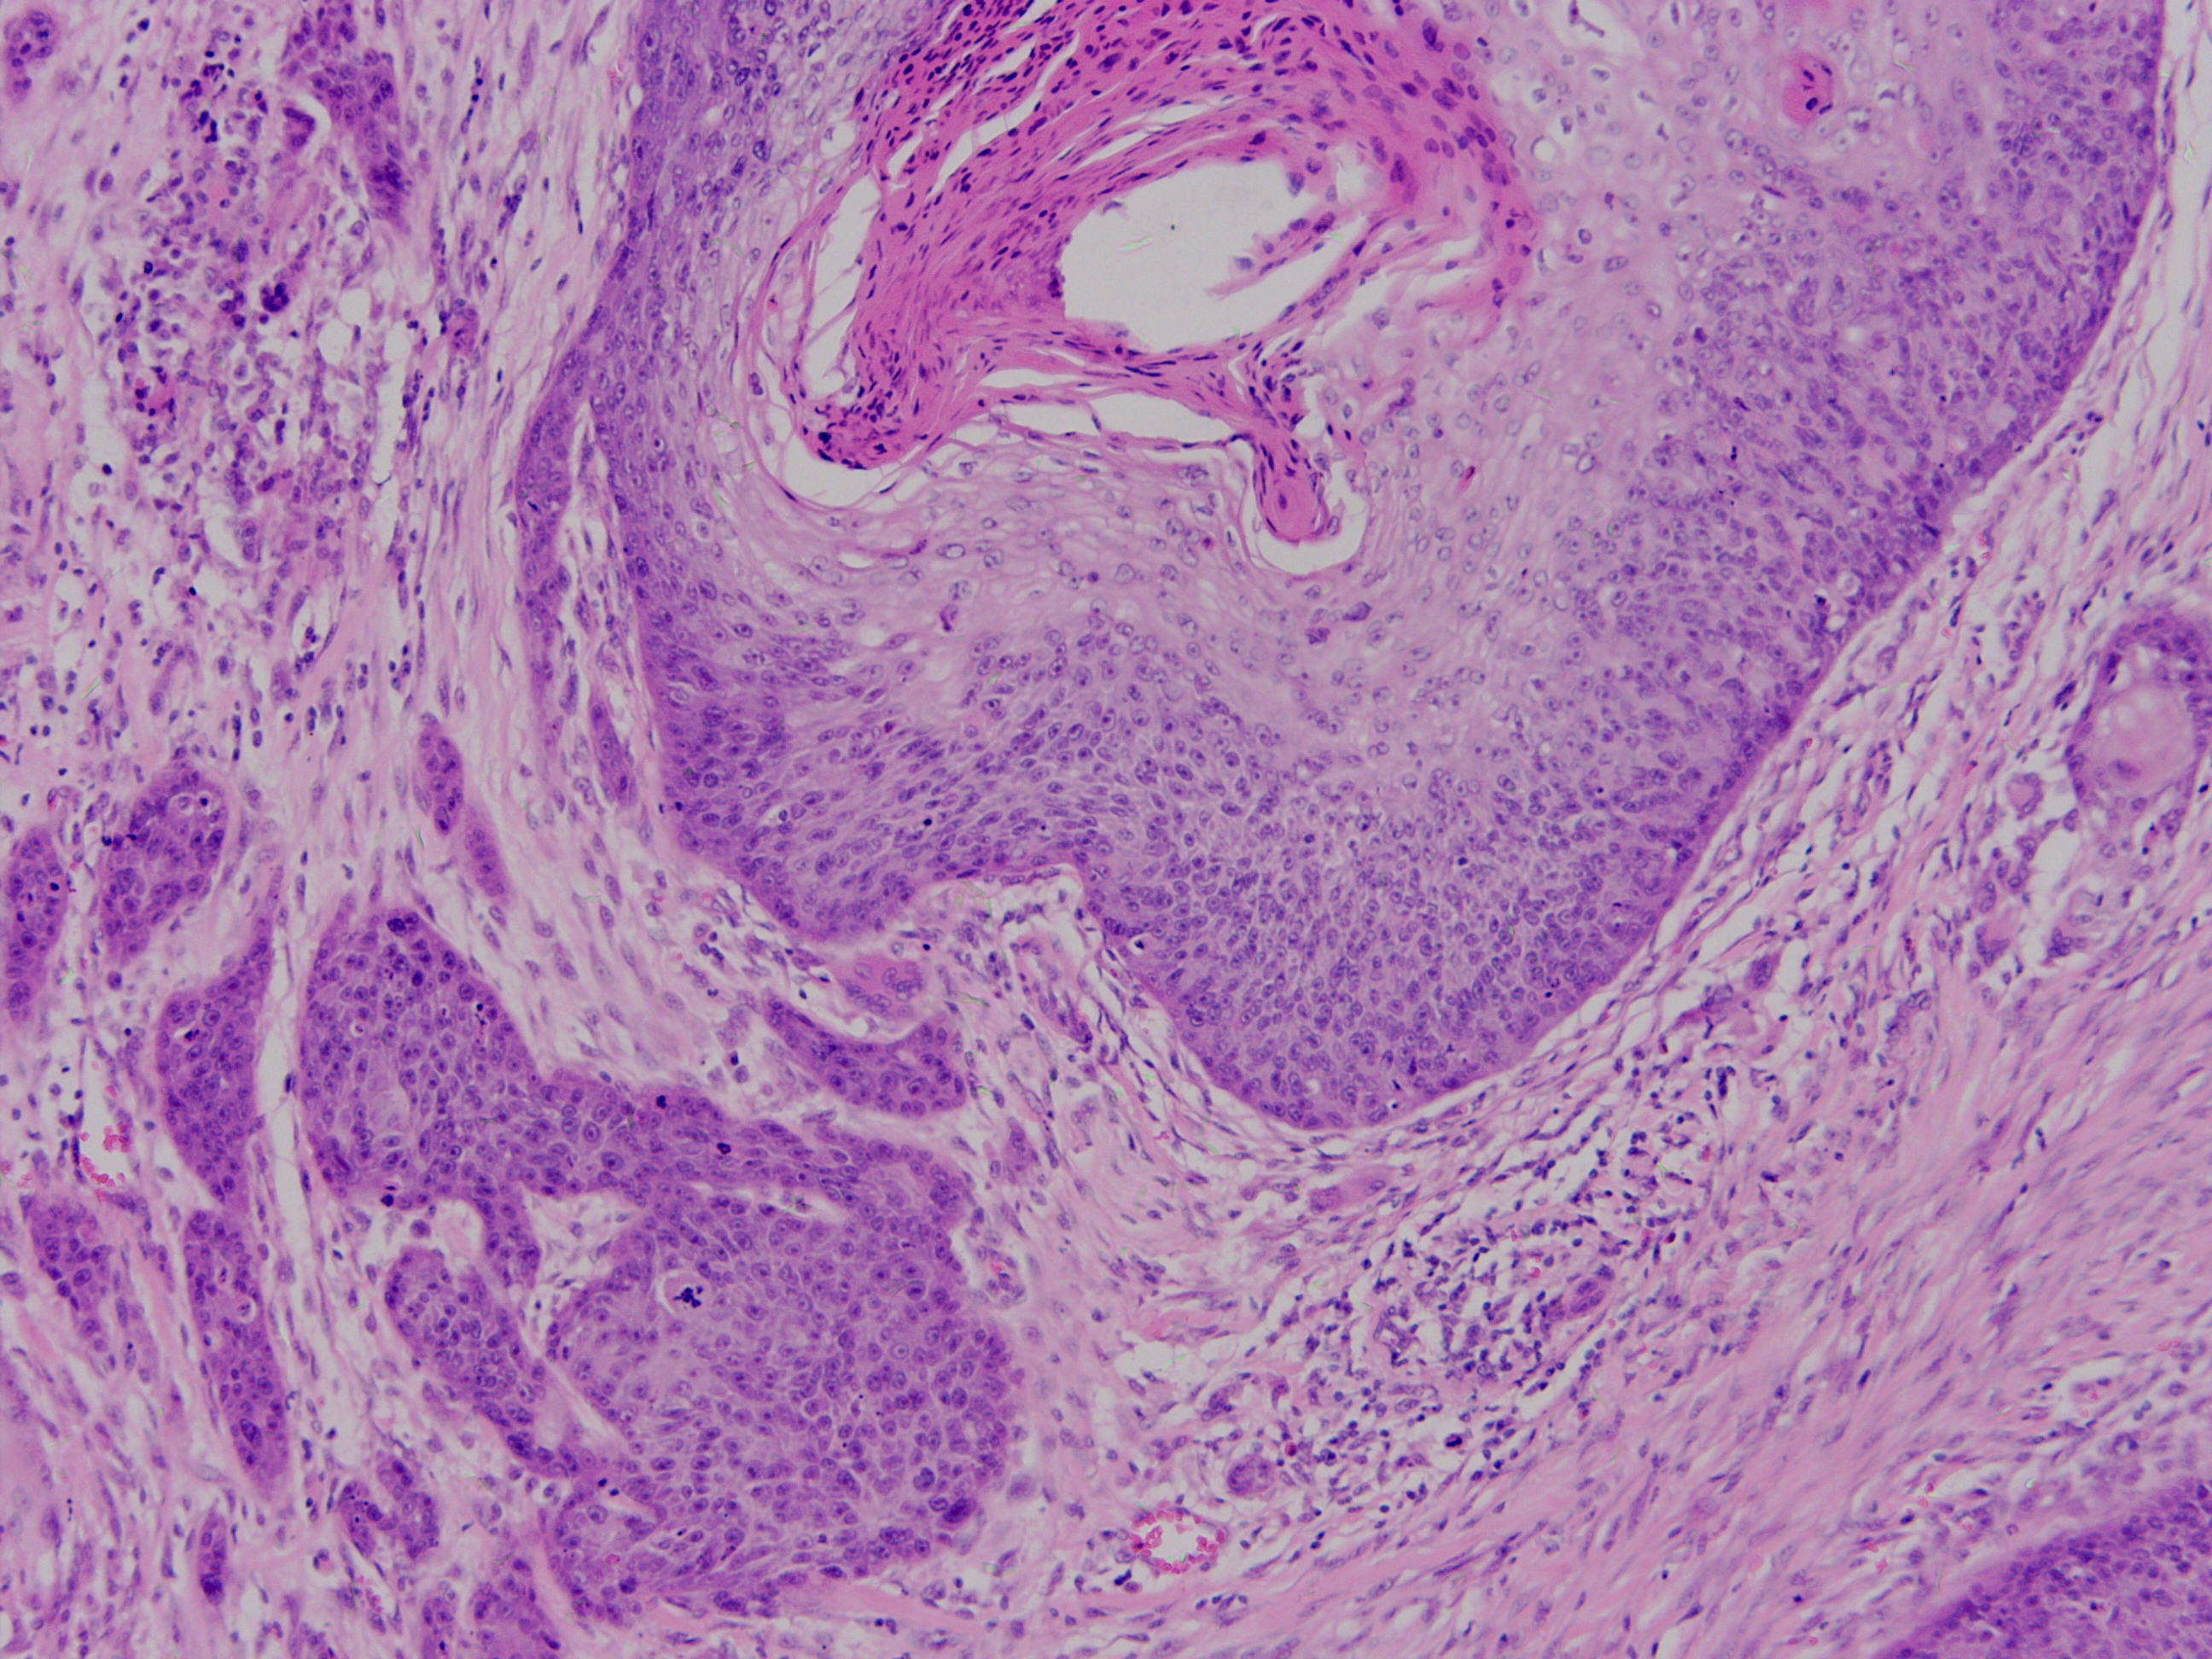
(H&E, 10× objective)
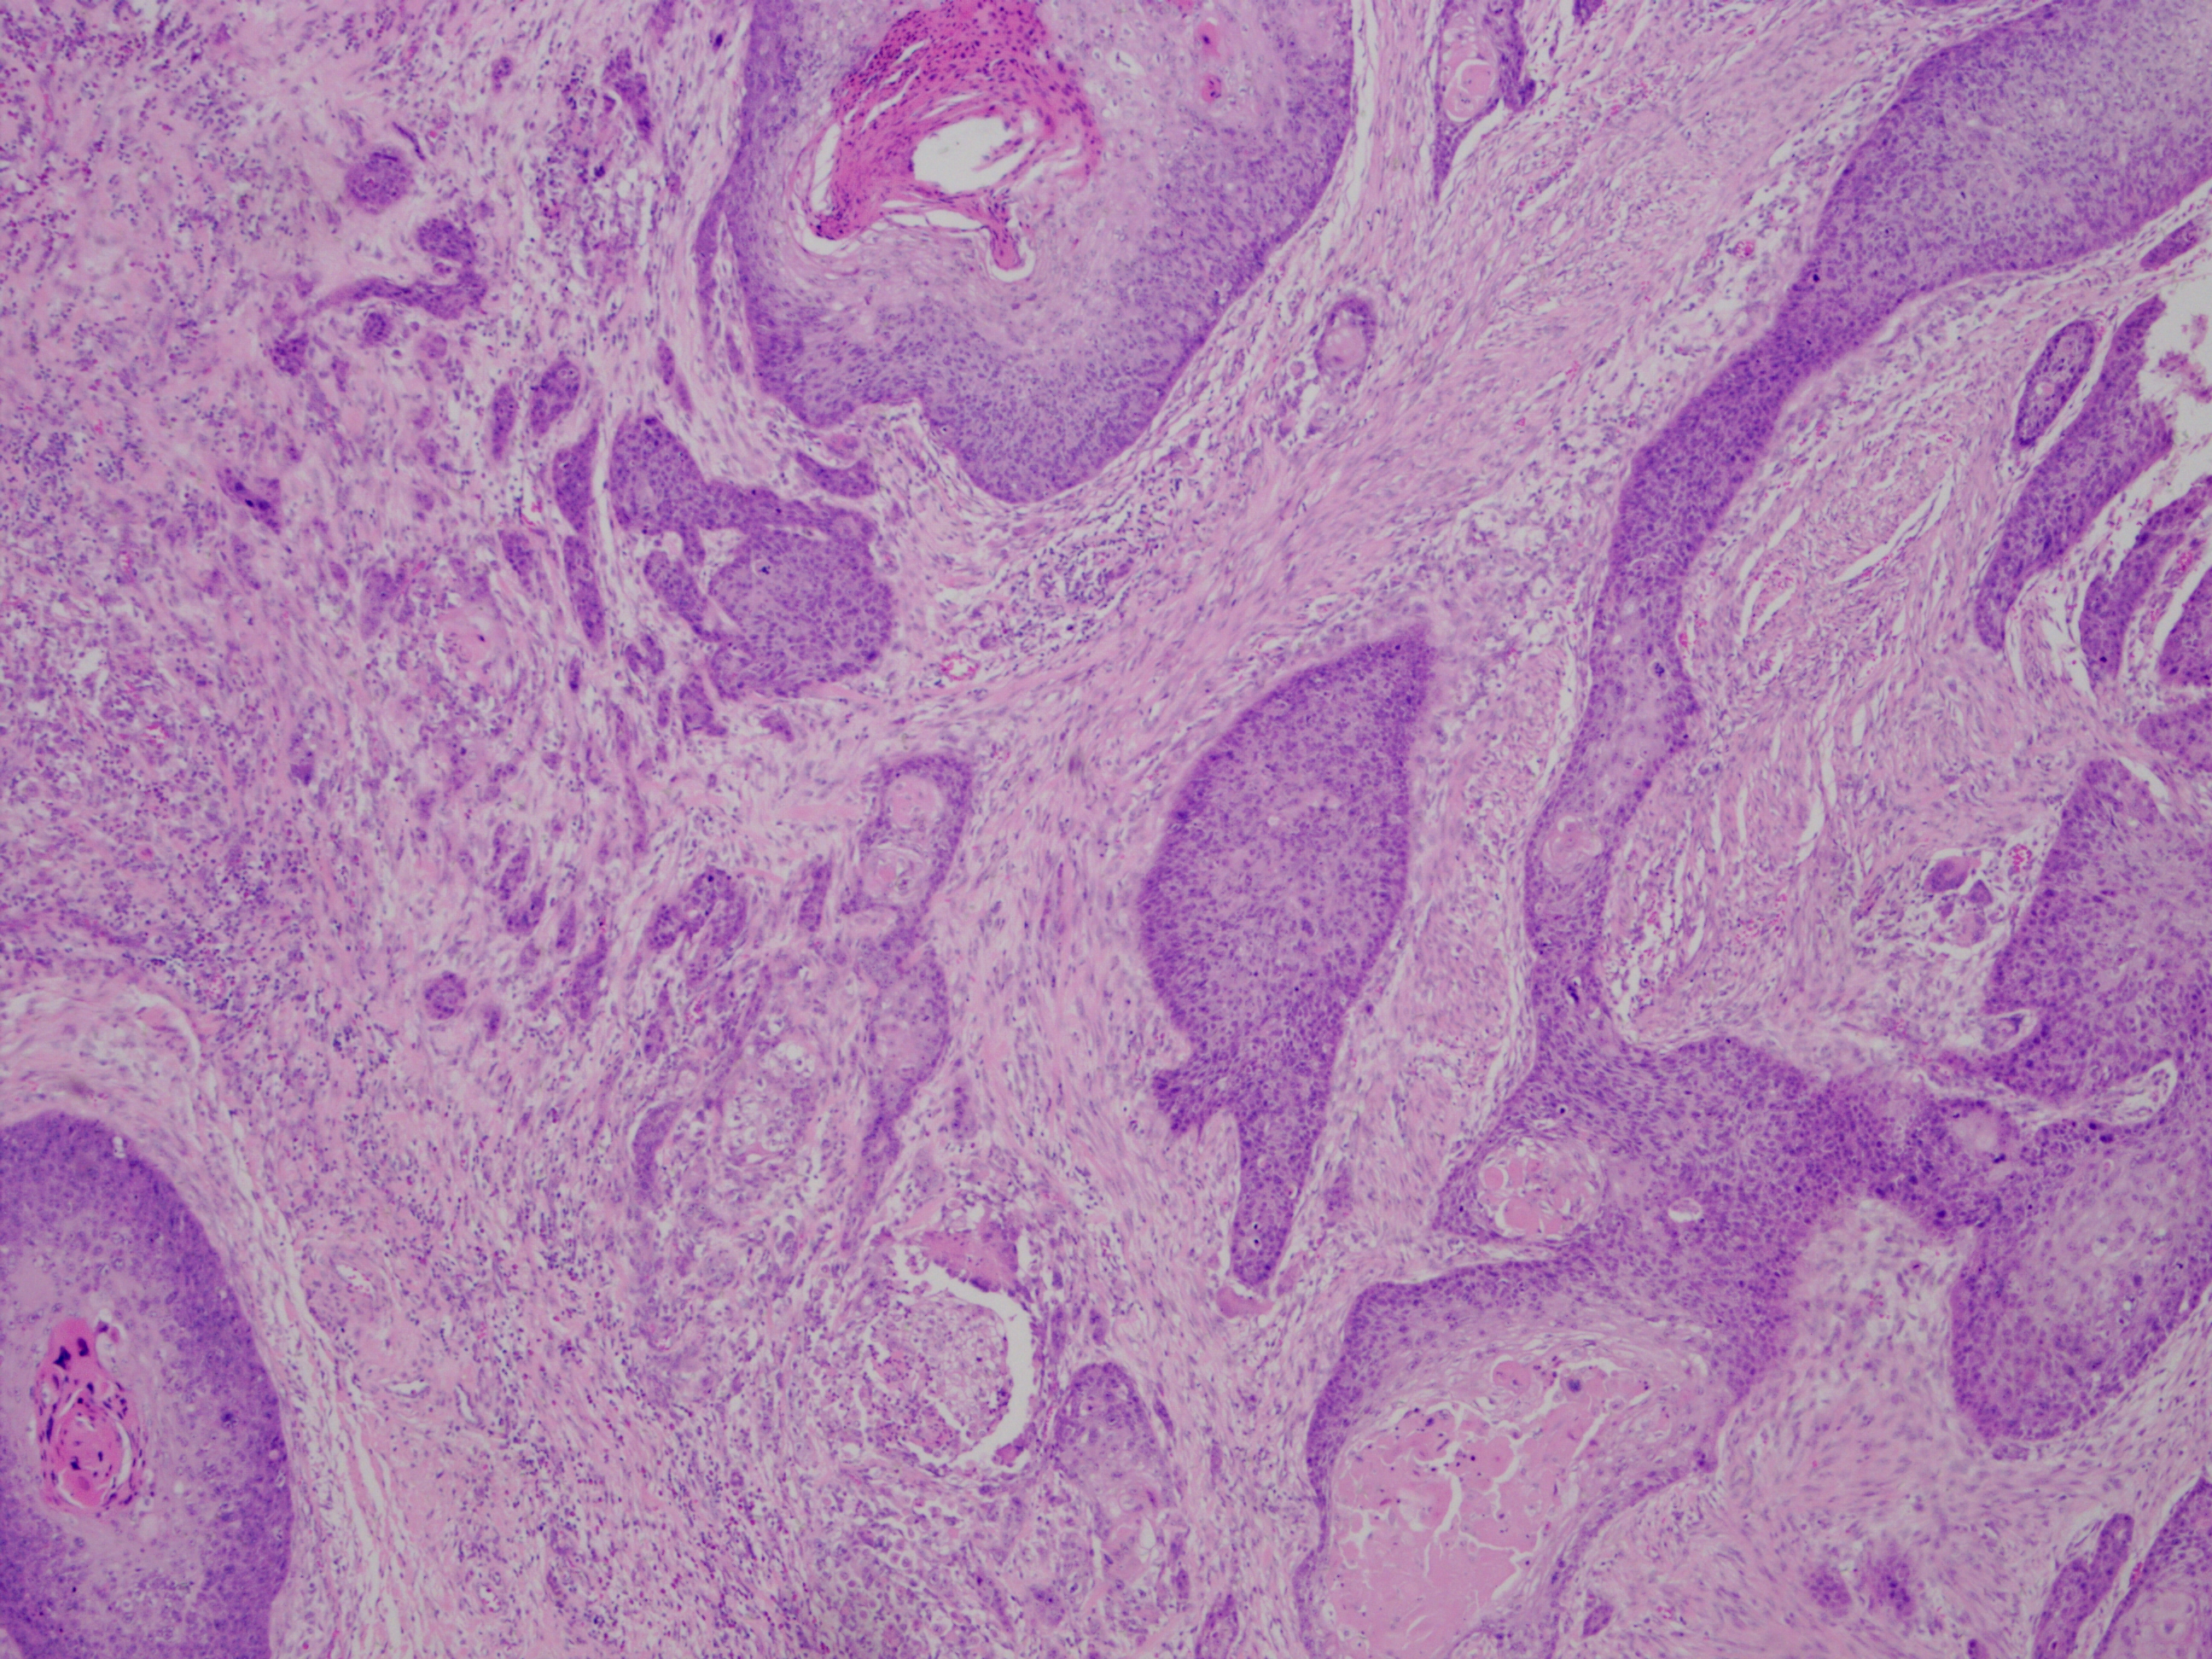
(H&E, 4× objective)
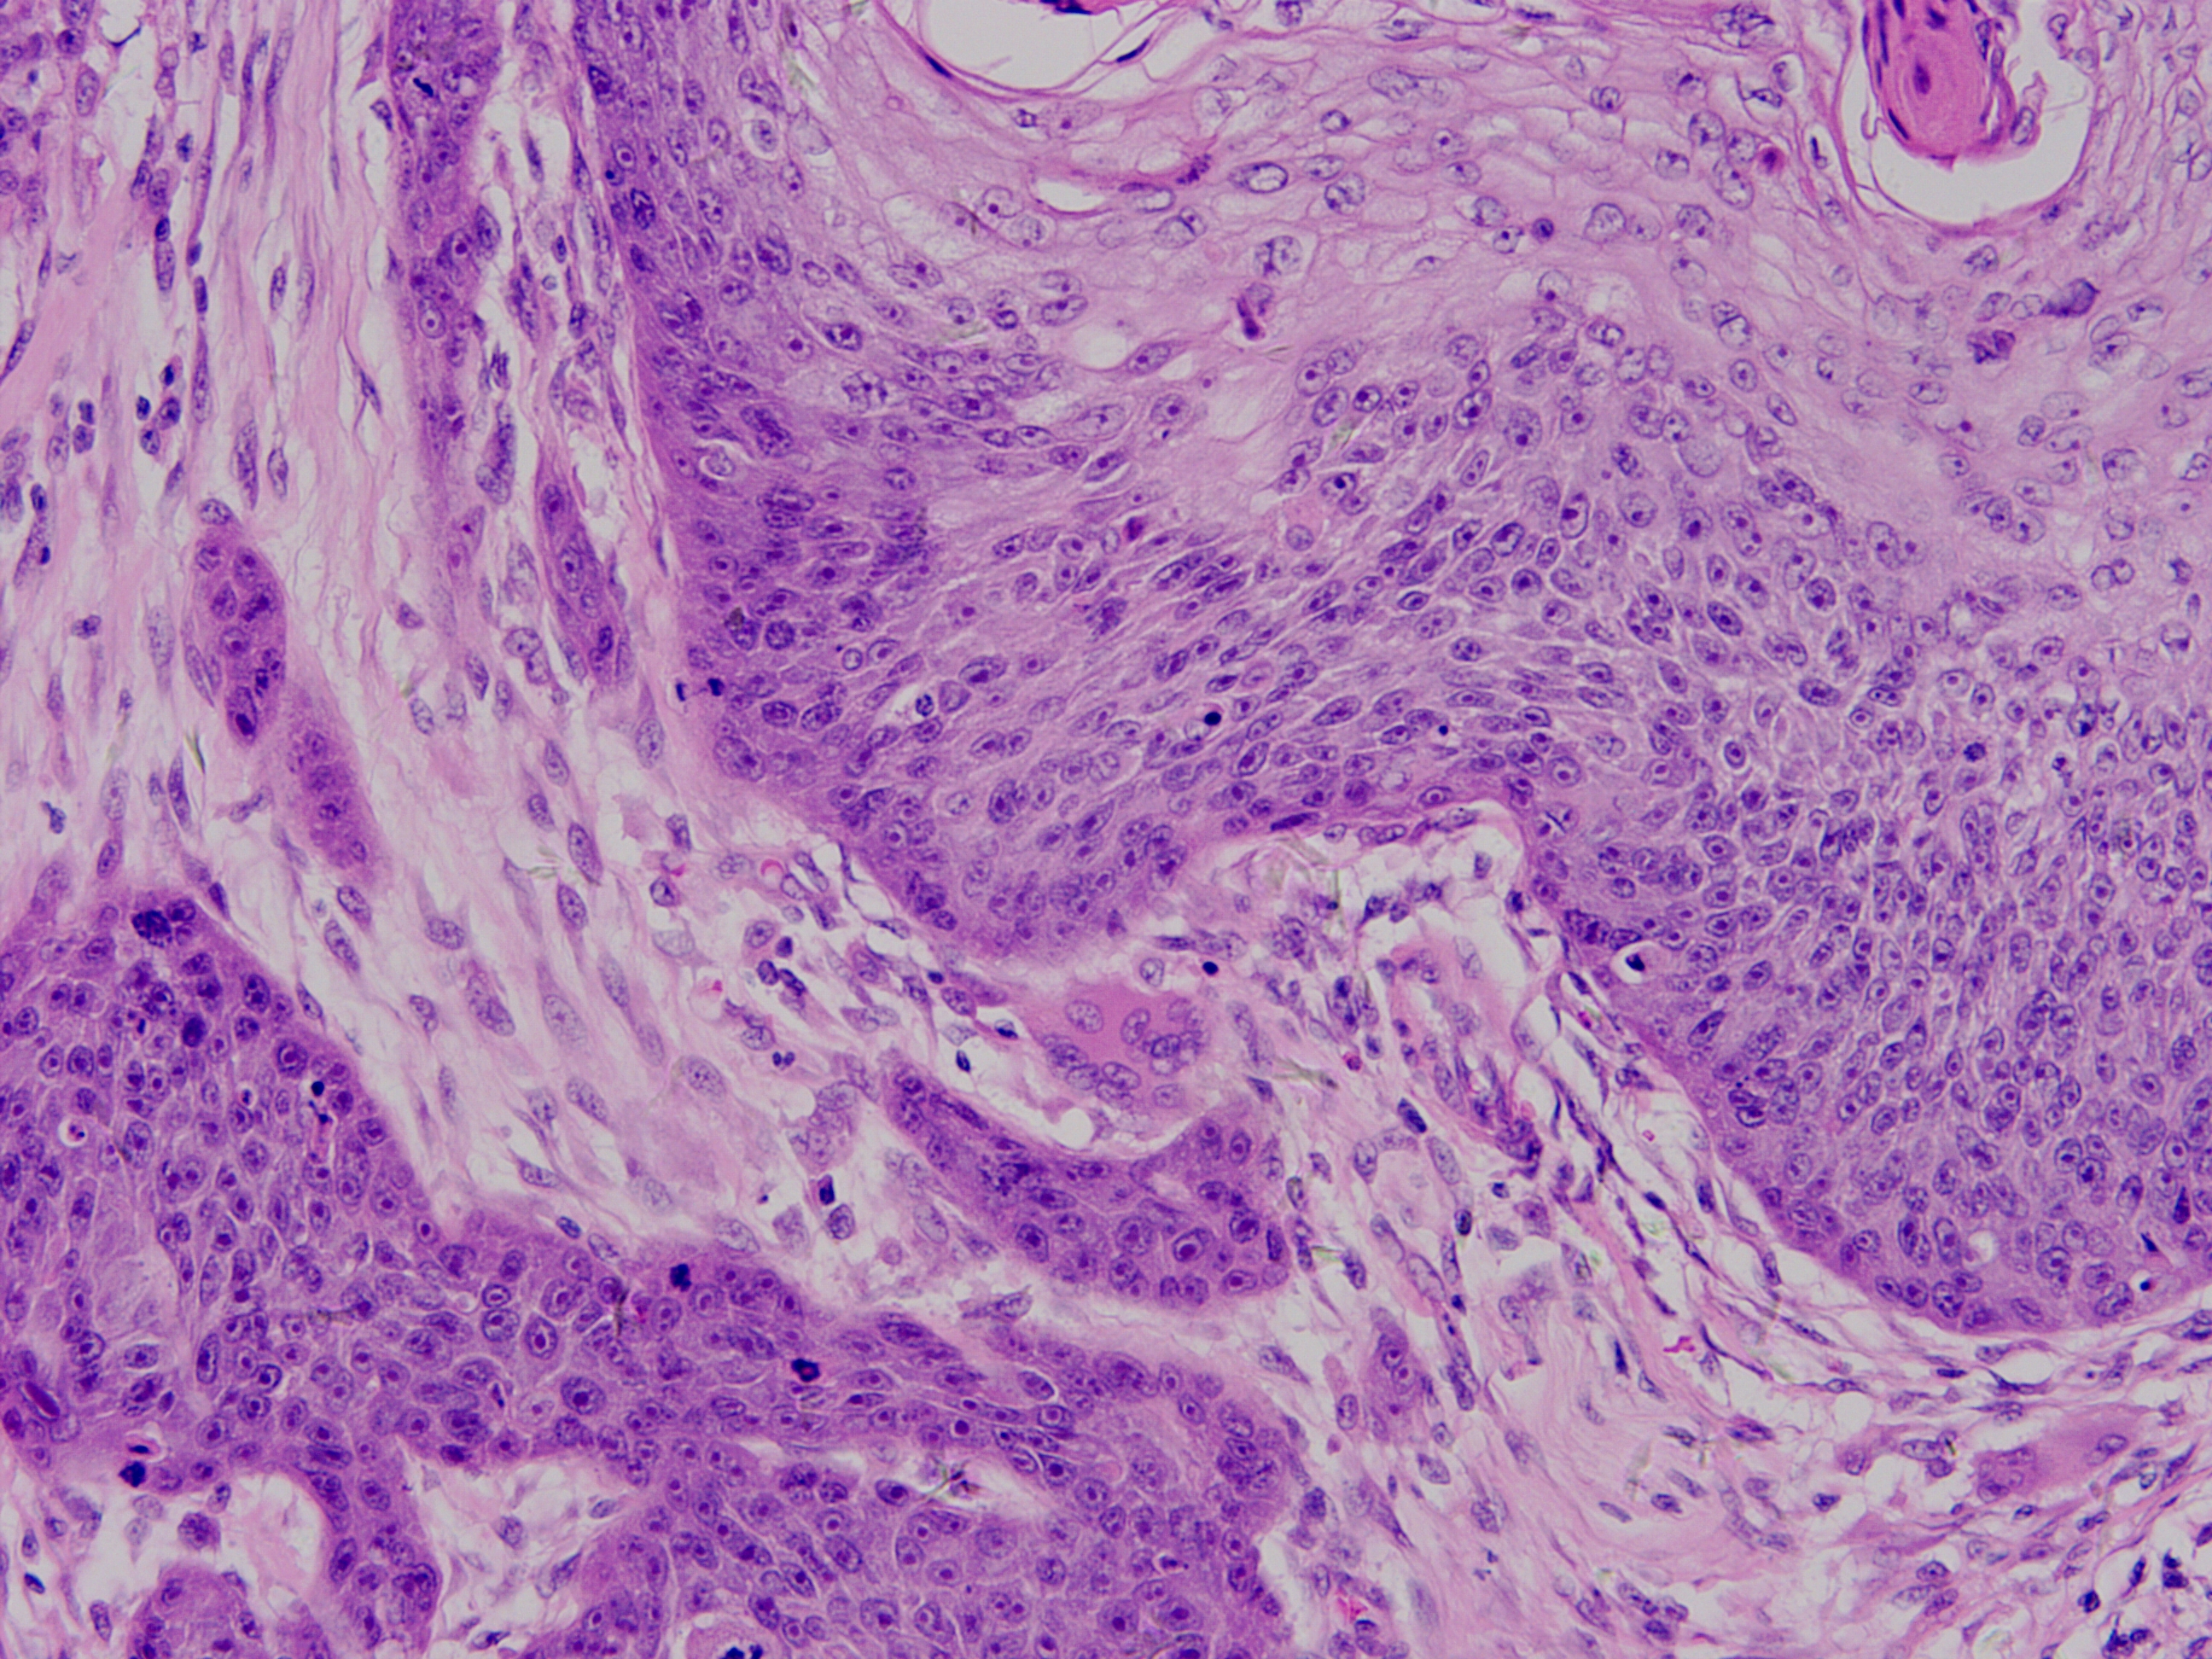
(H&E, 20× objective)
H&E-stained tissue from a patient who had surgery for a lesion of the floor of the mouth. The photos show the core of the tumor.
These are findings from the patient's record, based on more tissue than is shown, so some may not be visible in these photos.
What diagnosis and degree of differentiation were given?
Oral squamous cell carcinoma, well differentiated.
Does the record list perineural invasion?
No, none was recorded.
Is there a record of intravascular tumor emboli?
Yes.
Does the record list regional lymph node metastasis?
No, none was recorded.
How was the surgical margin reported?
Clear of tumor.